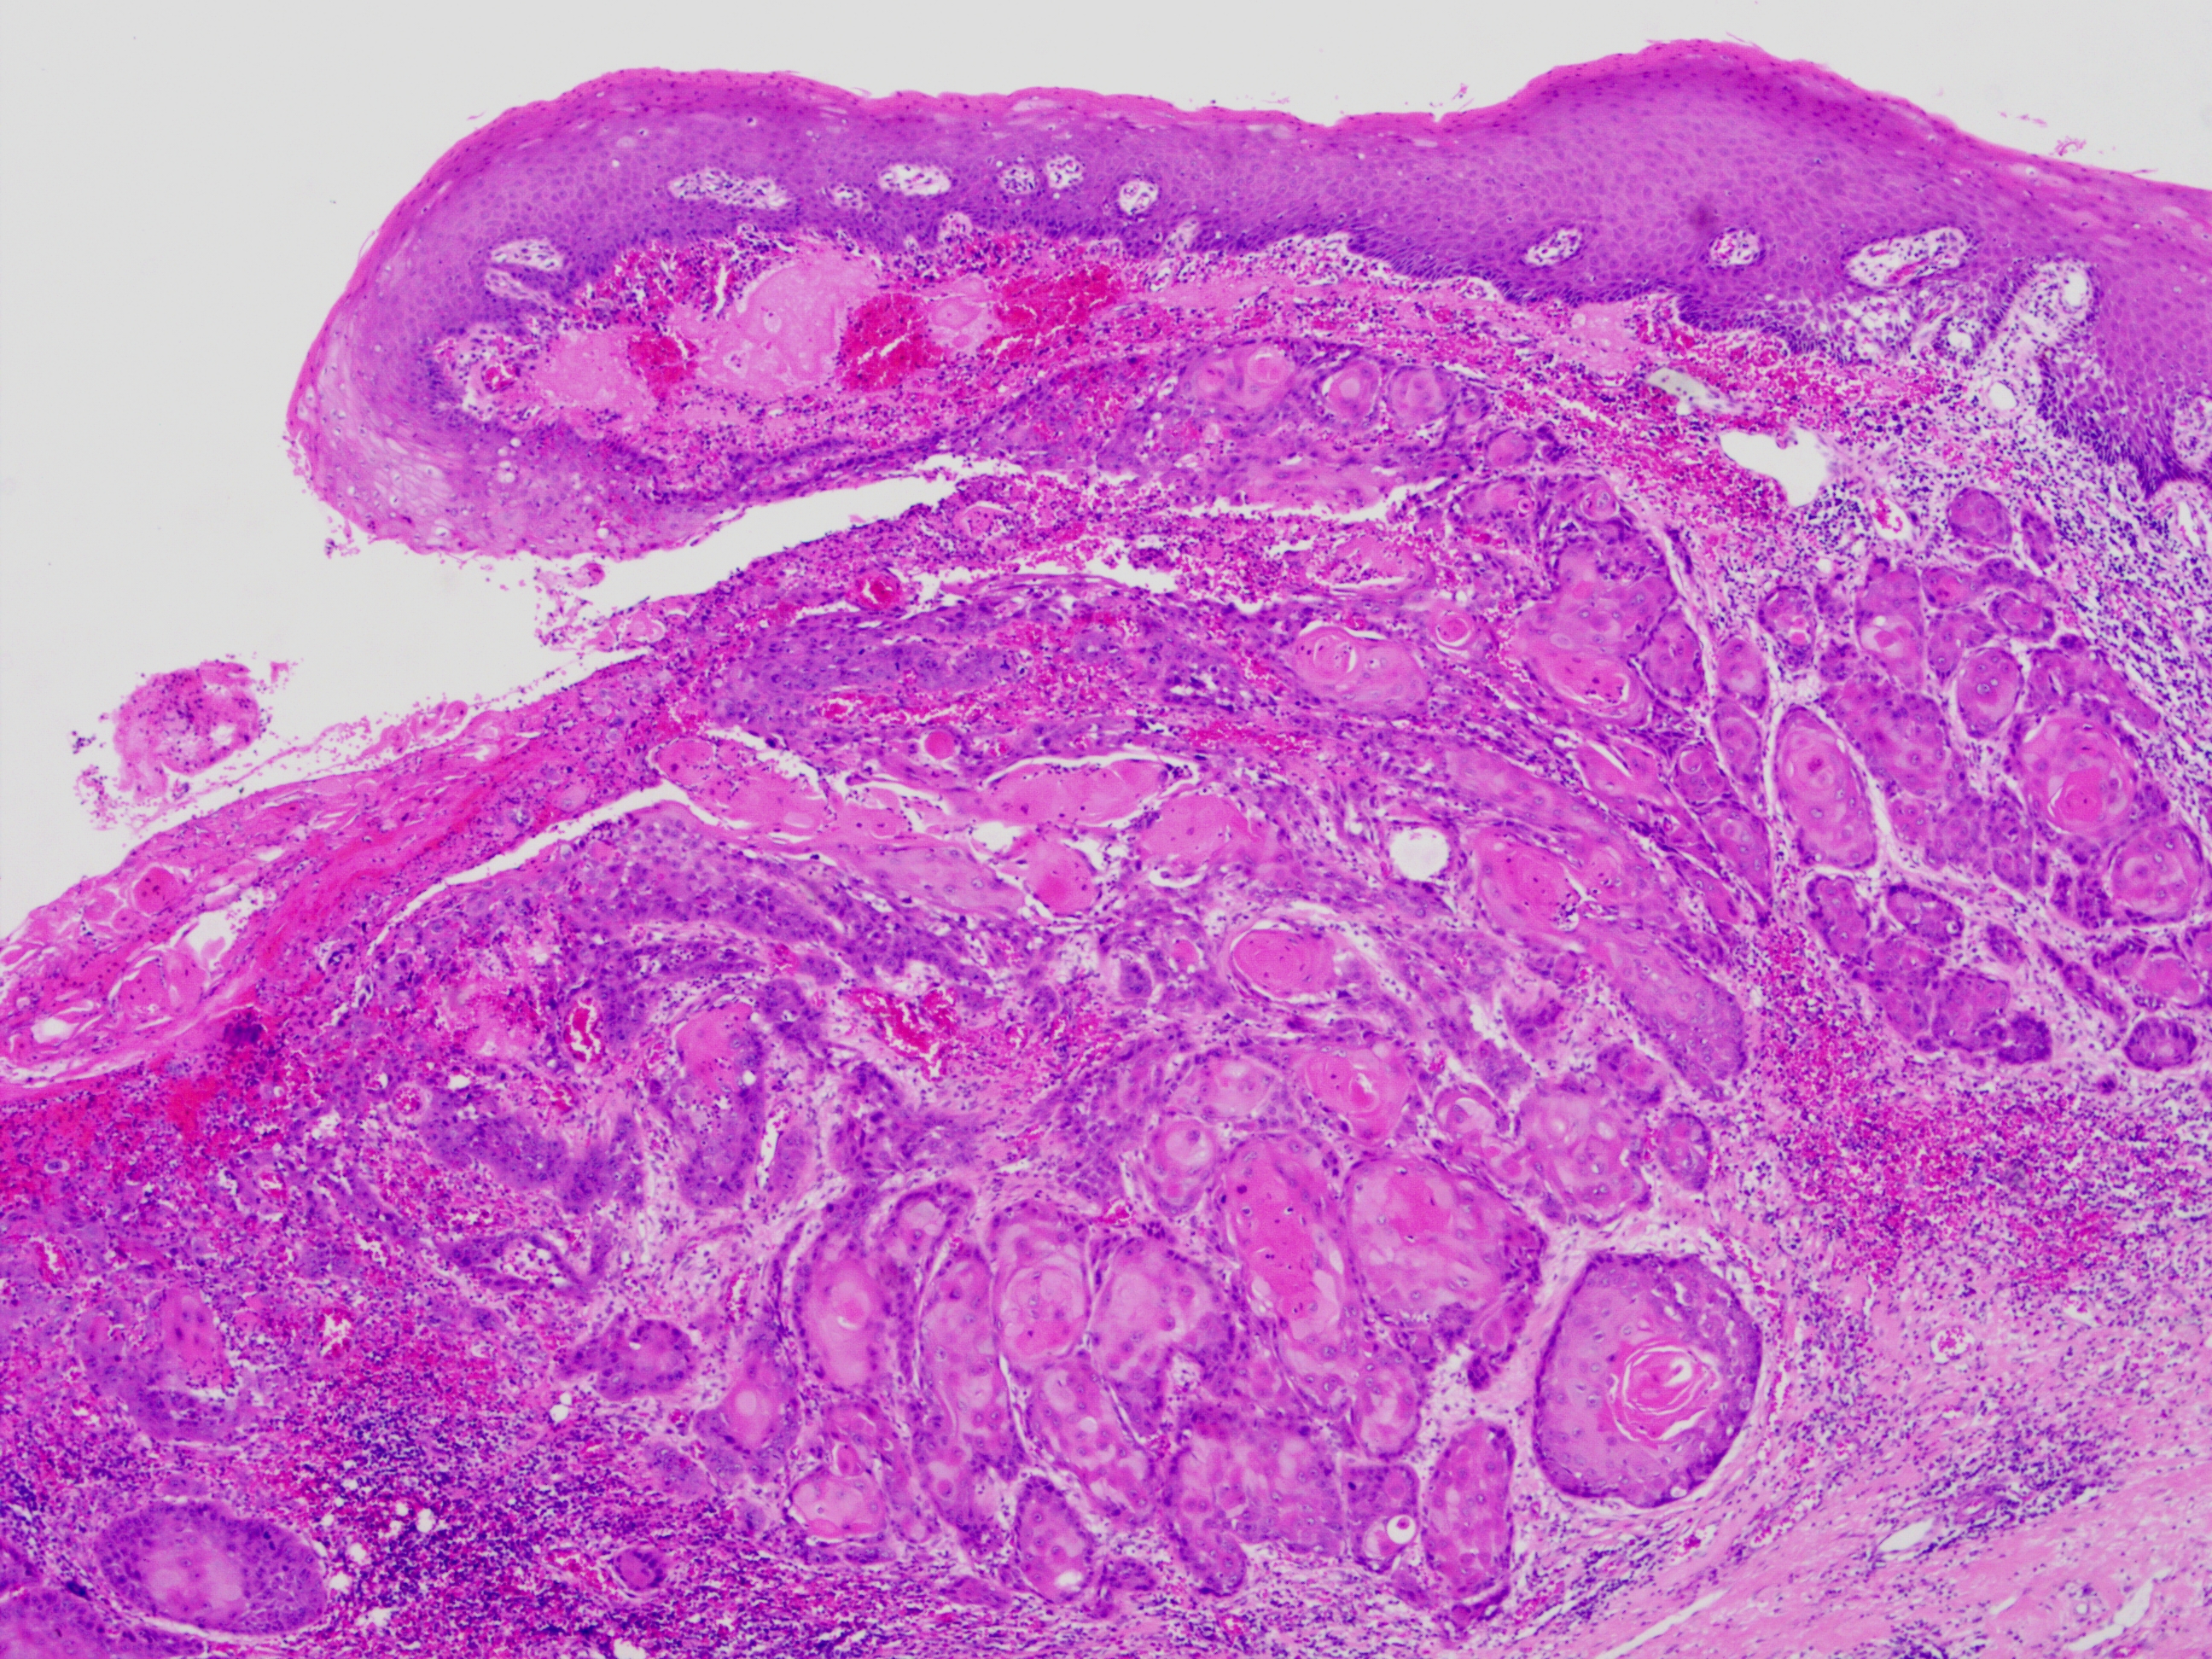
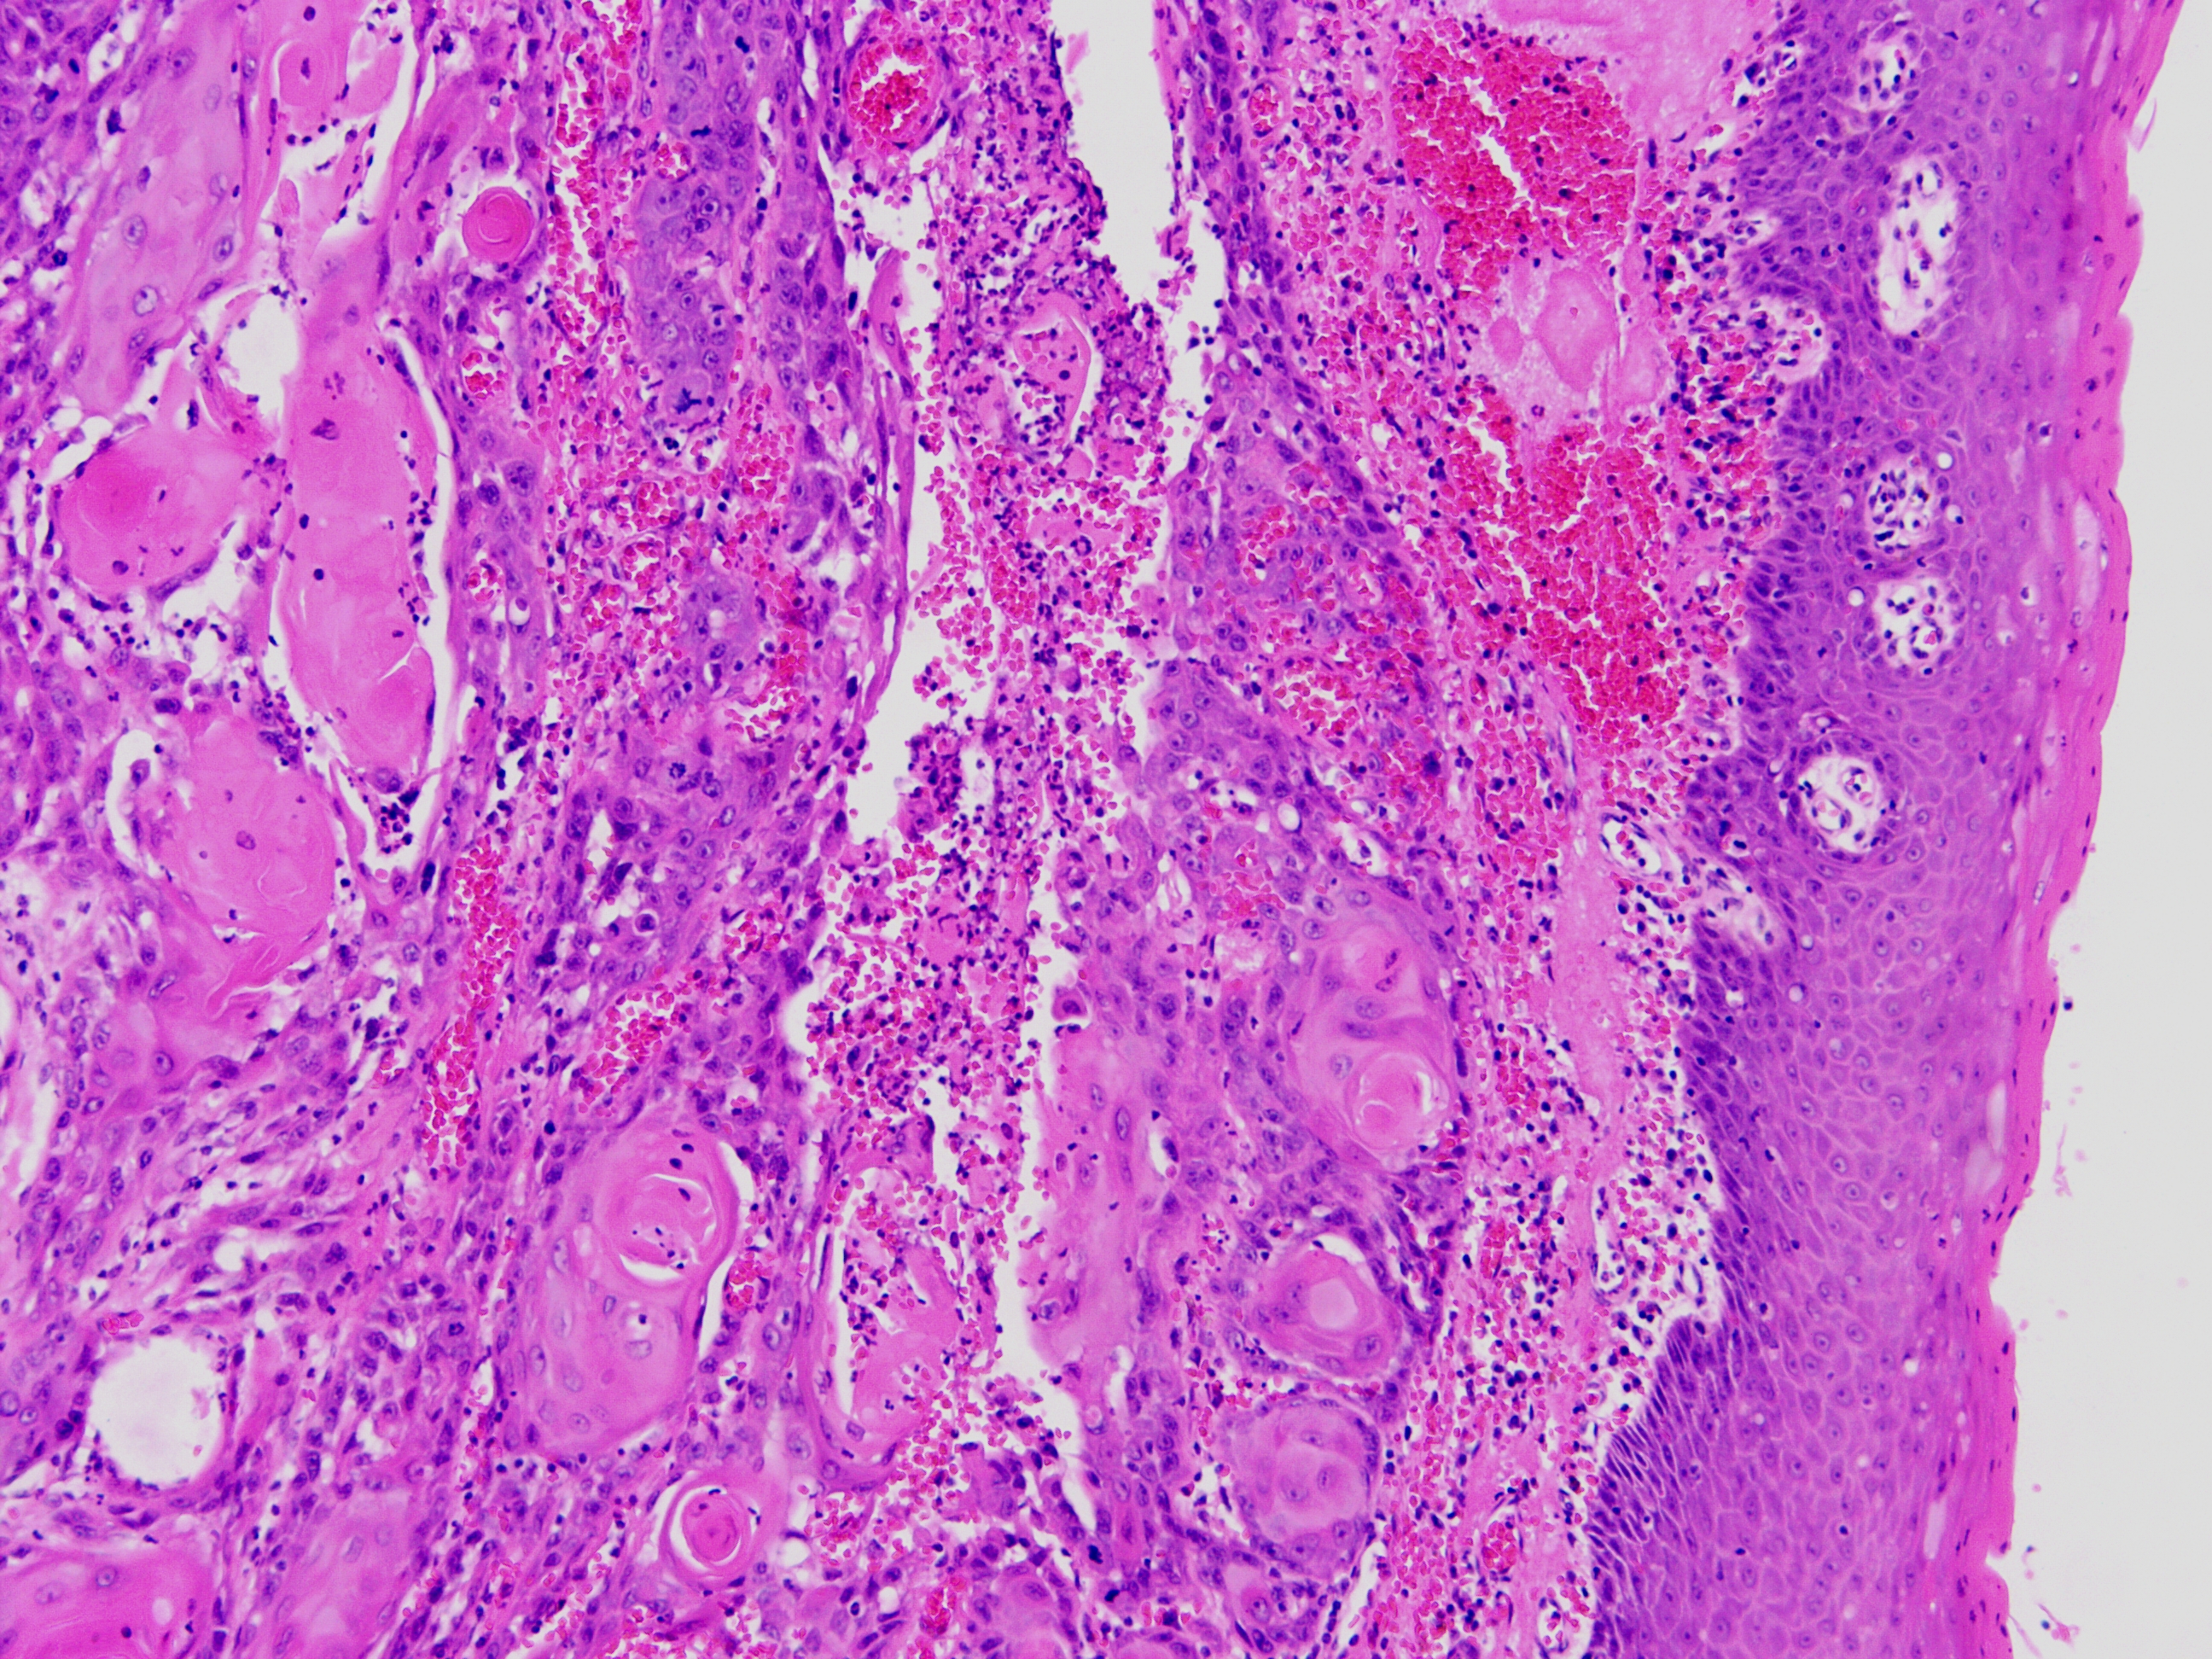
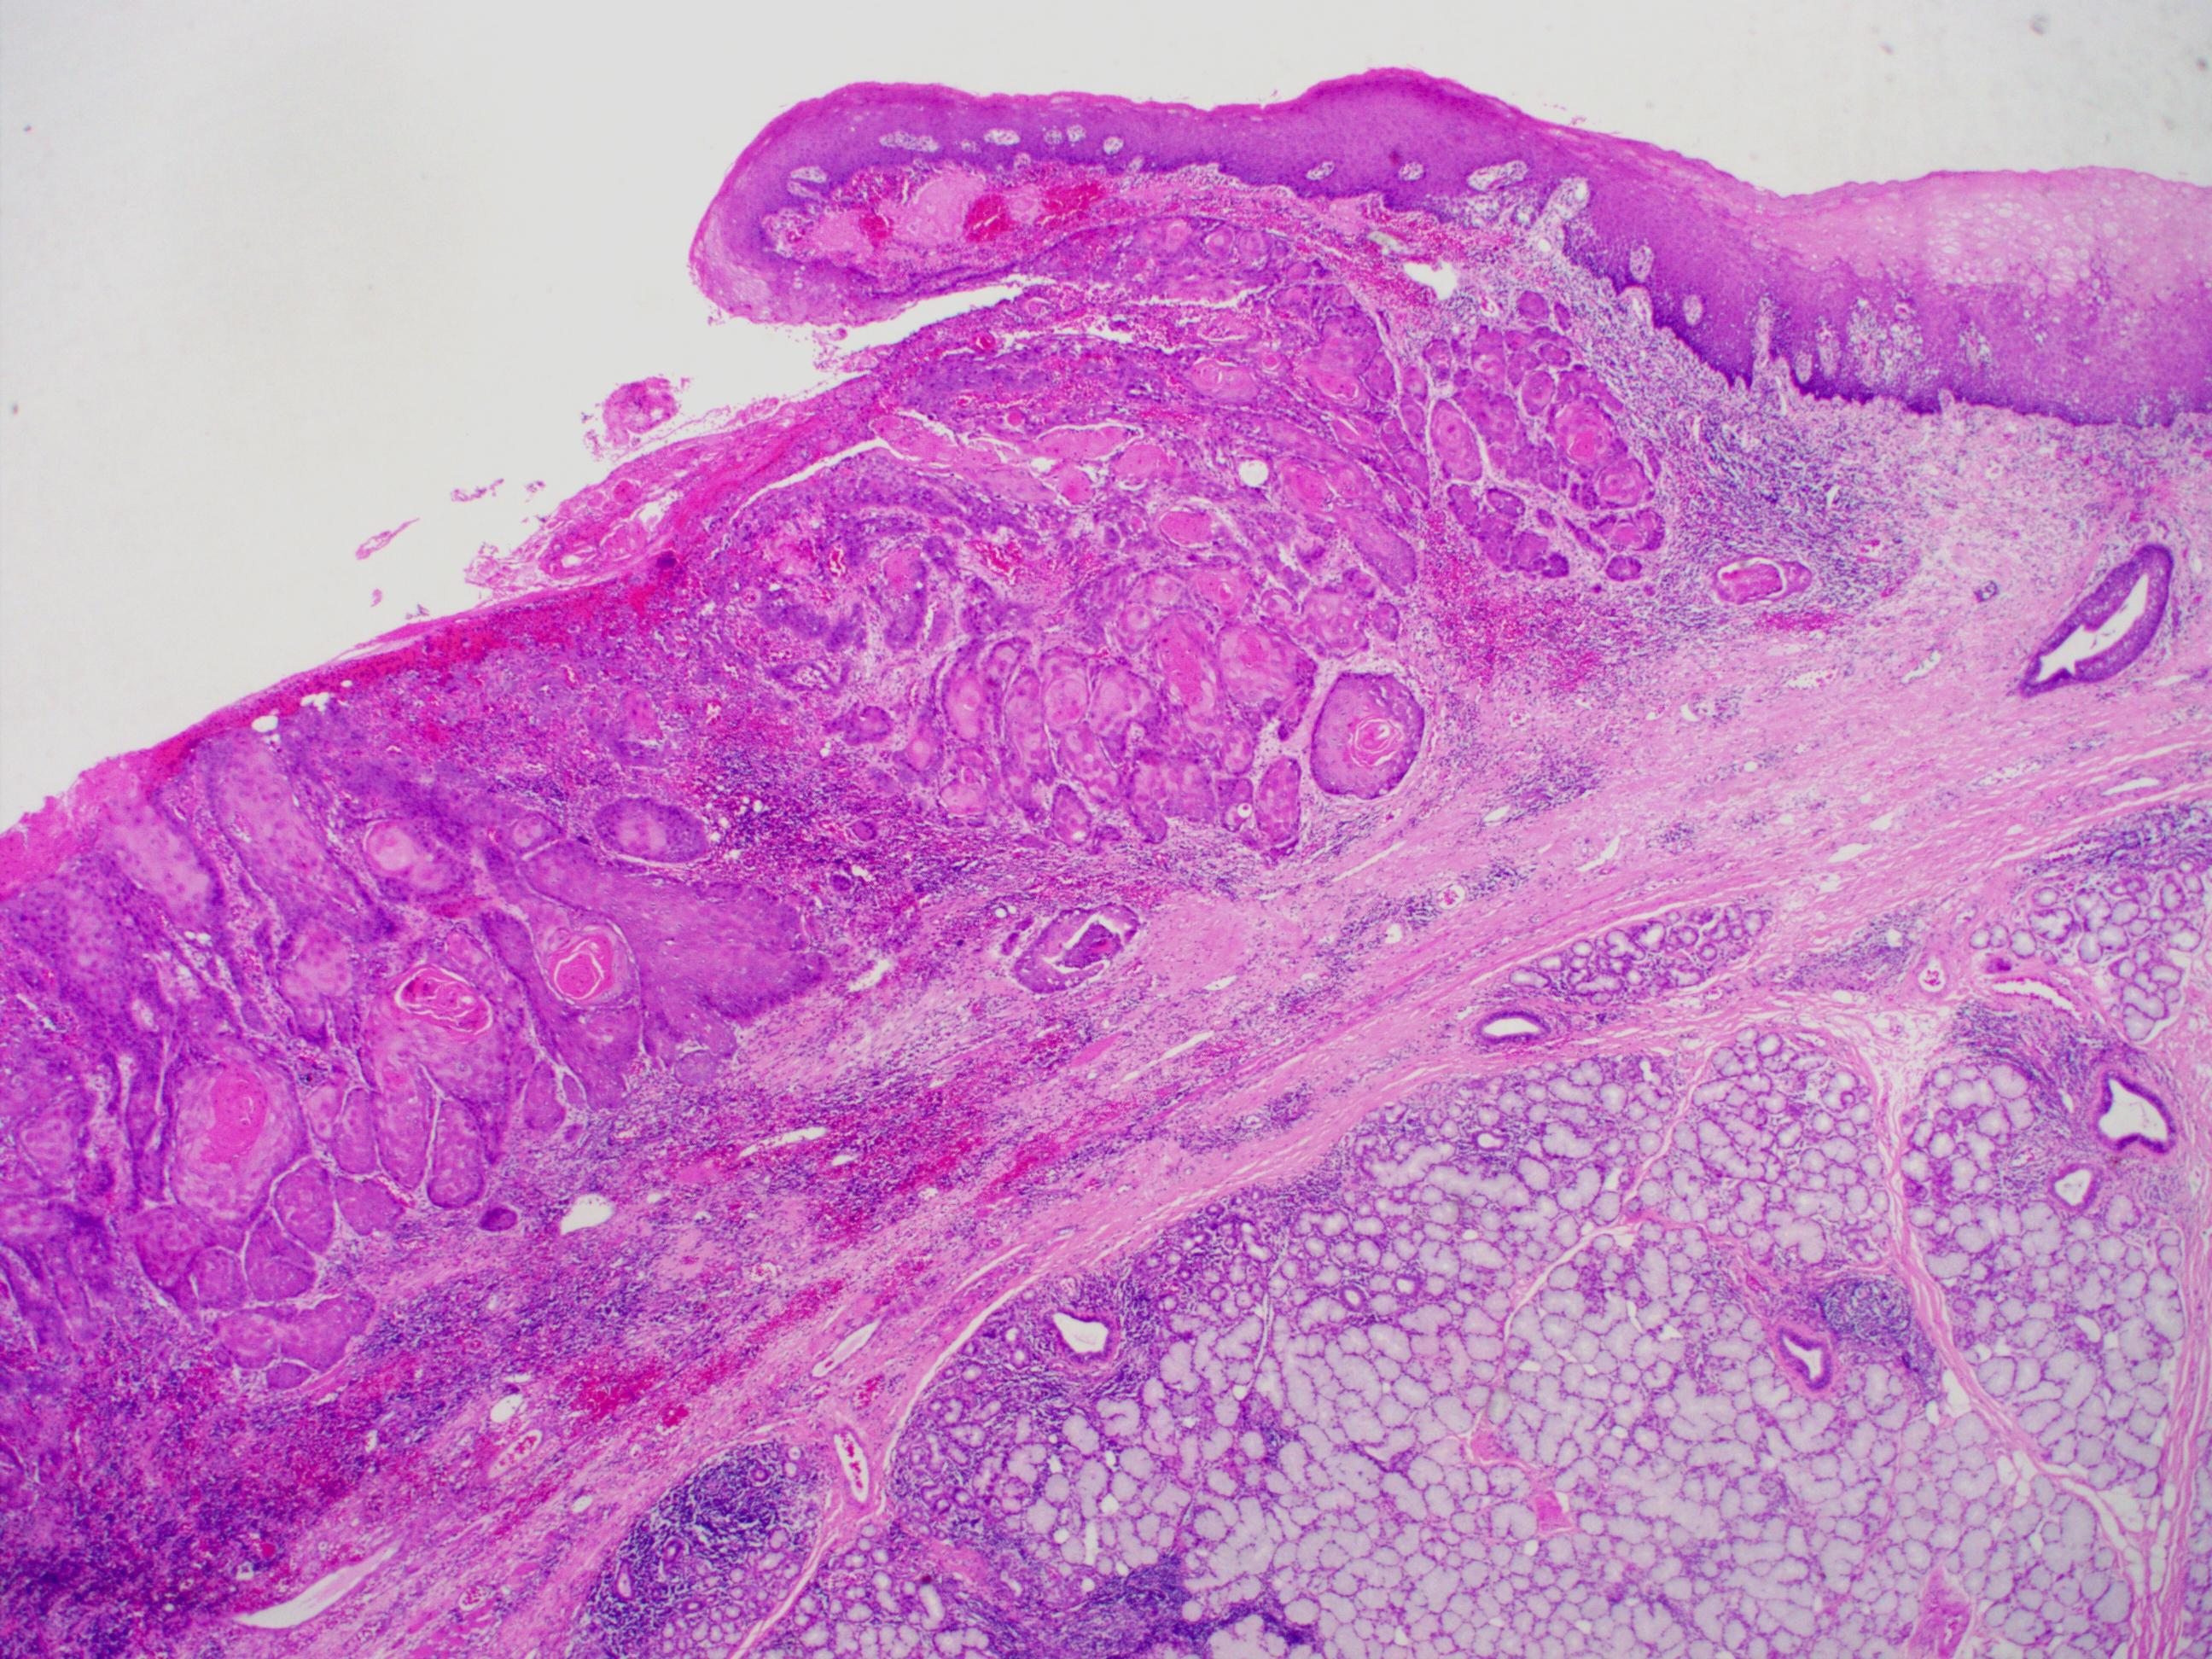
Light microscopy, hematoxylin and eosin stain, tissue from the oropharynx or palate. In view is the lesion at original magnifications of x40, x100 and x20, in that order.
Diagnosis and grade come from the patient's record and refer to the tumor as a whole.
The diagnosis is squamous cell carcinoma (SCC), well differentiated.